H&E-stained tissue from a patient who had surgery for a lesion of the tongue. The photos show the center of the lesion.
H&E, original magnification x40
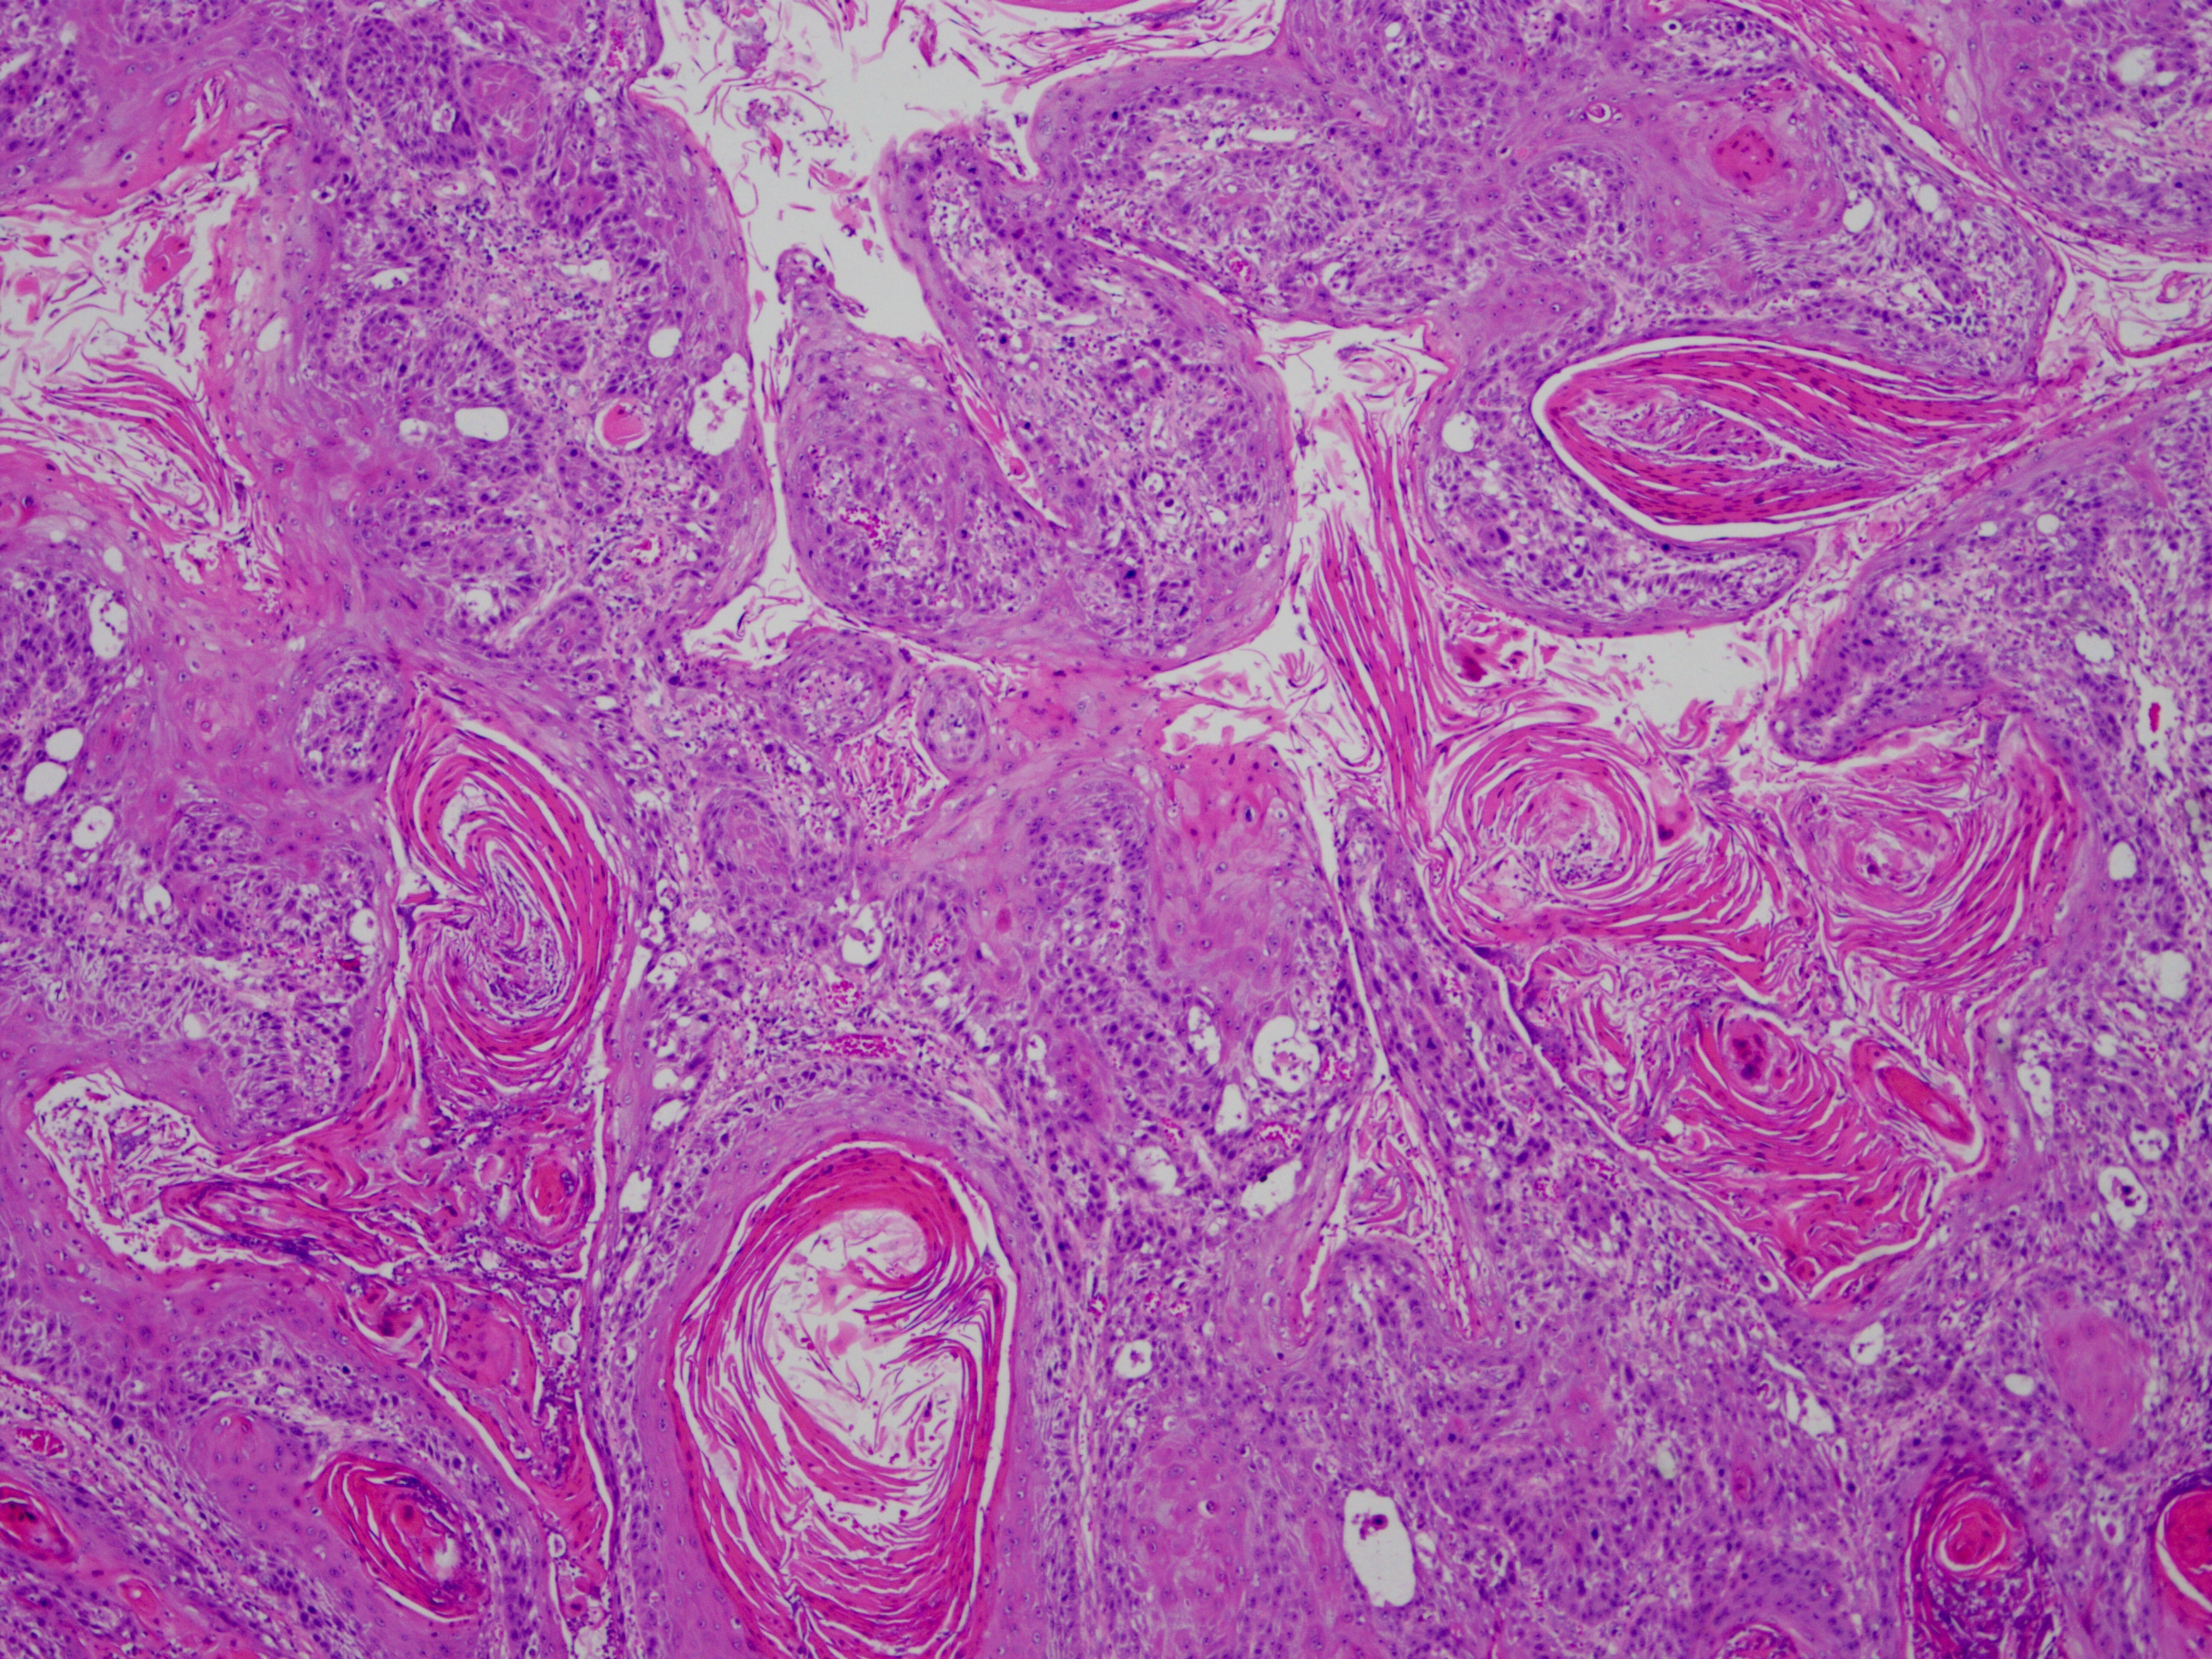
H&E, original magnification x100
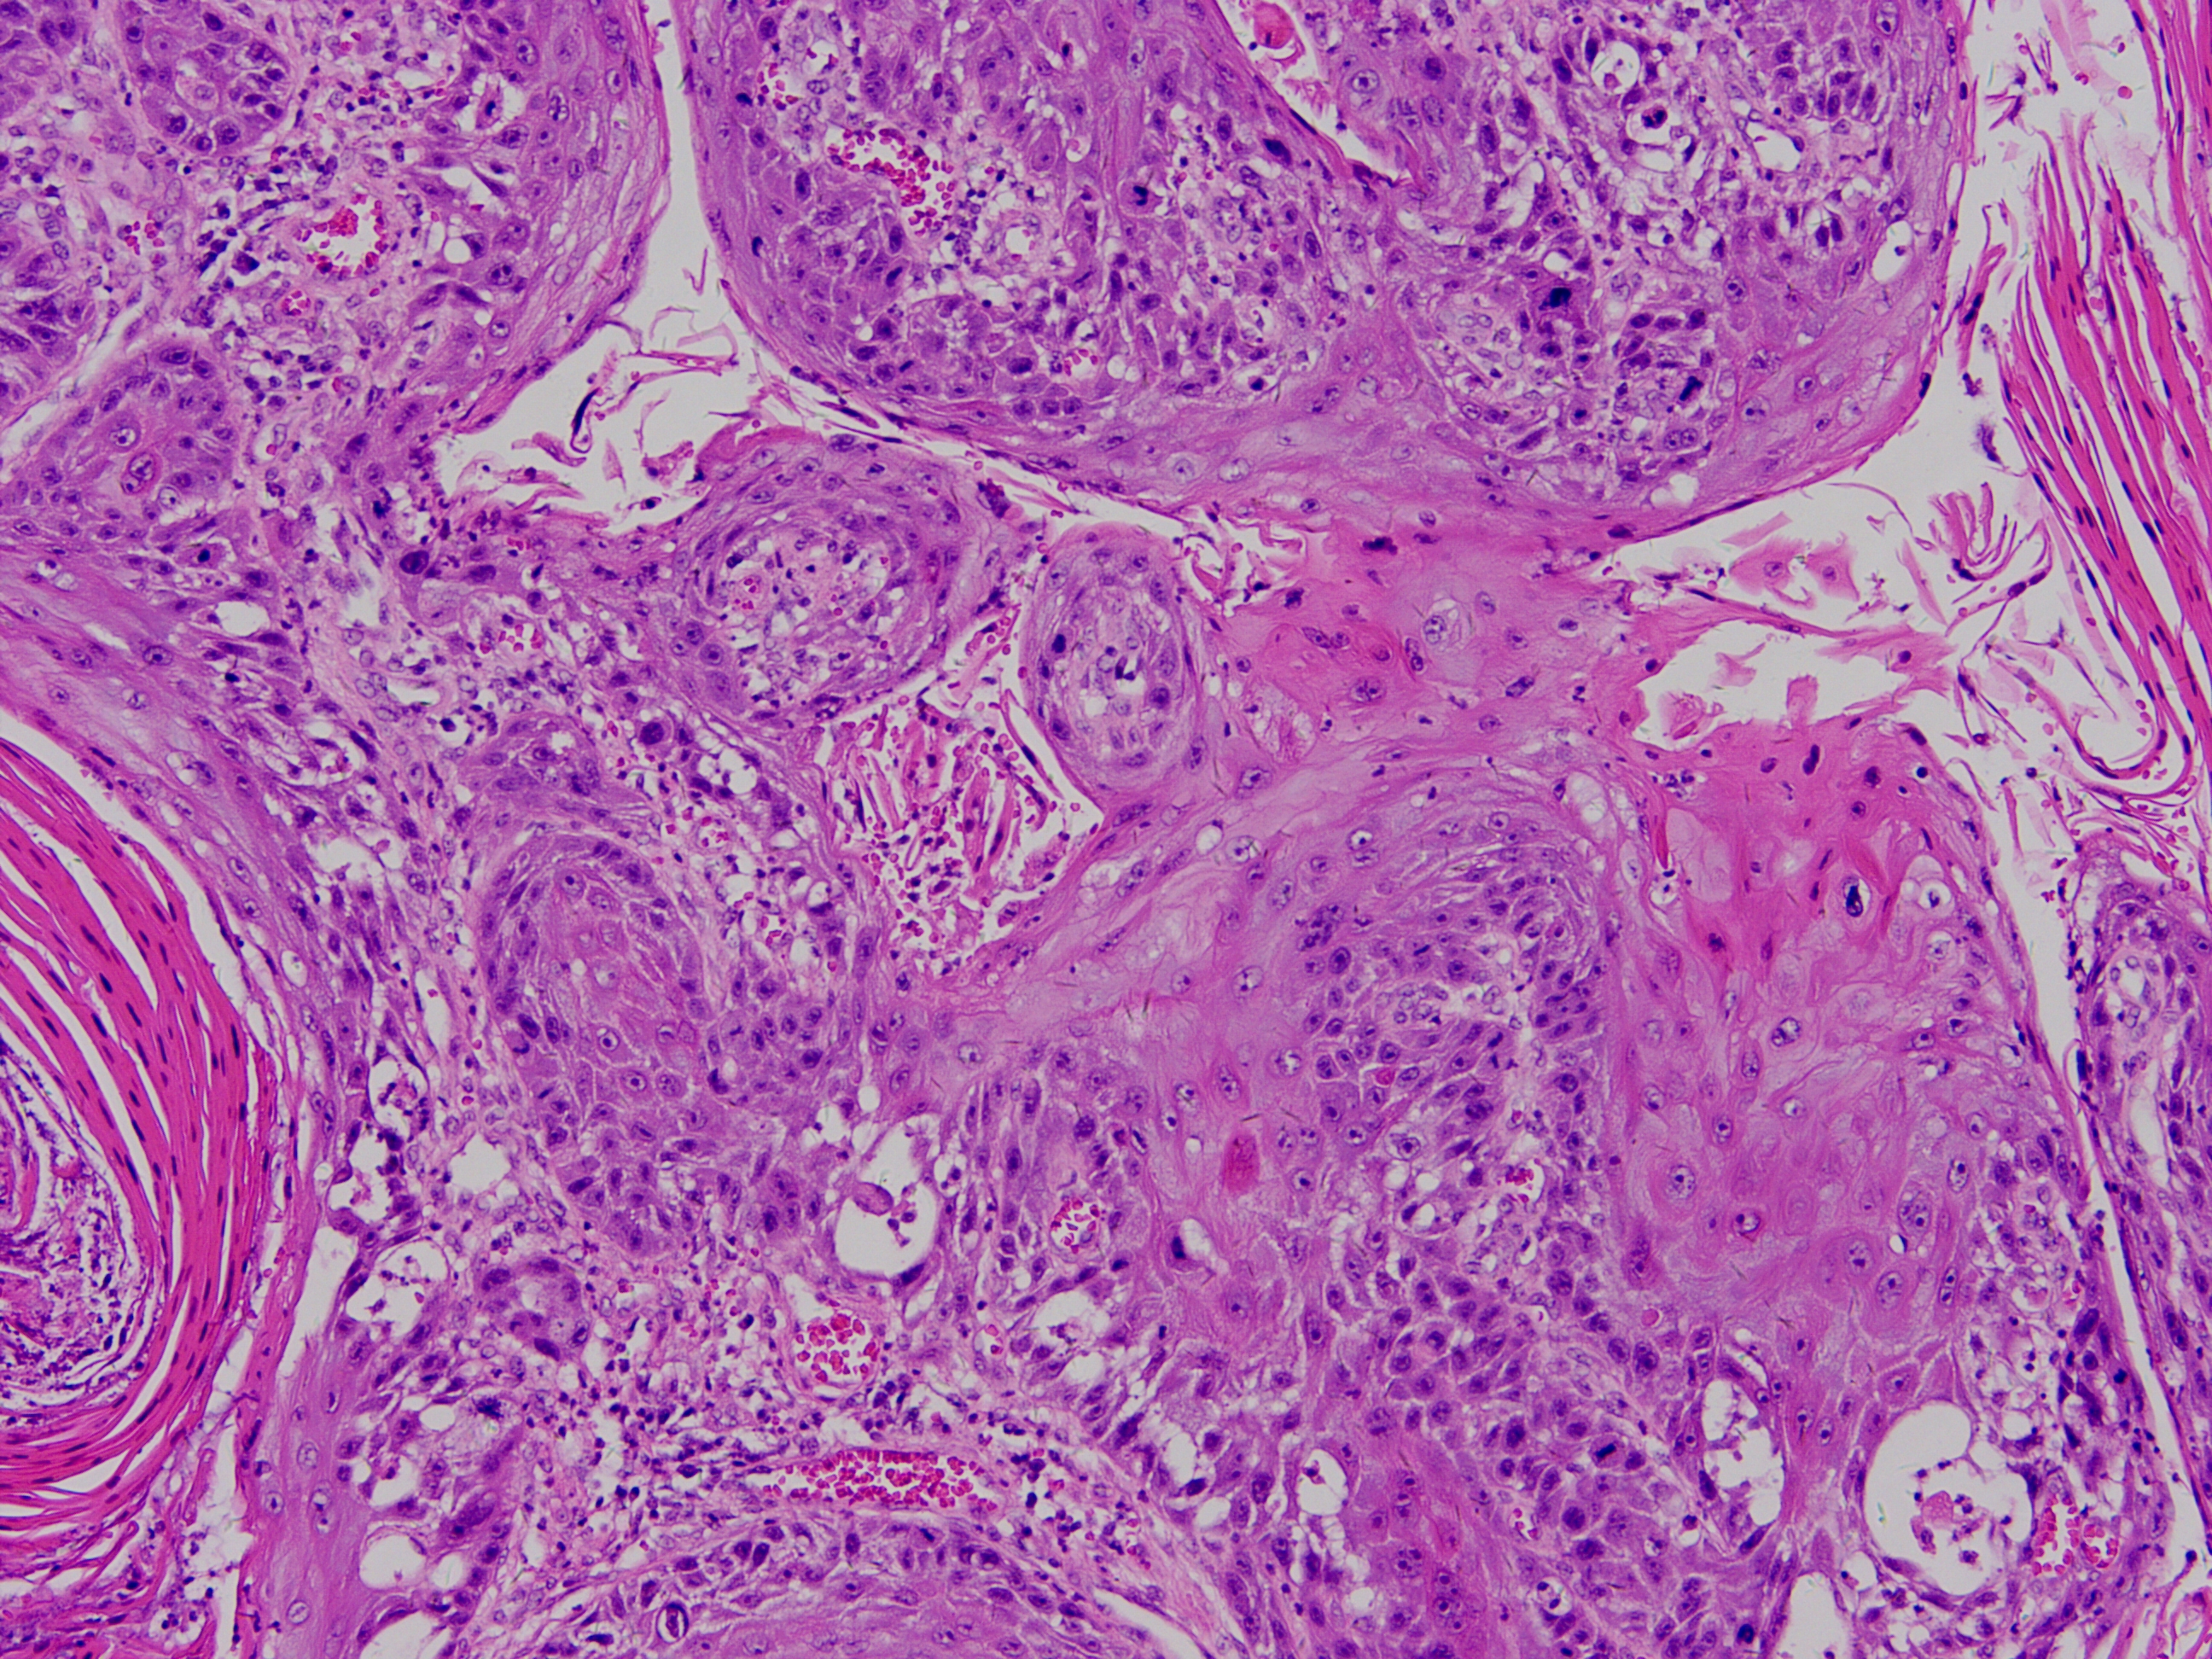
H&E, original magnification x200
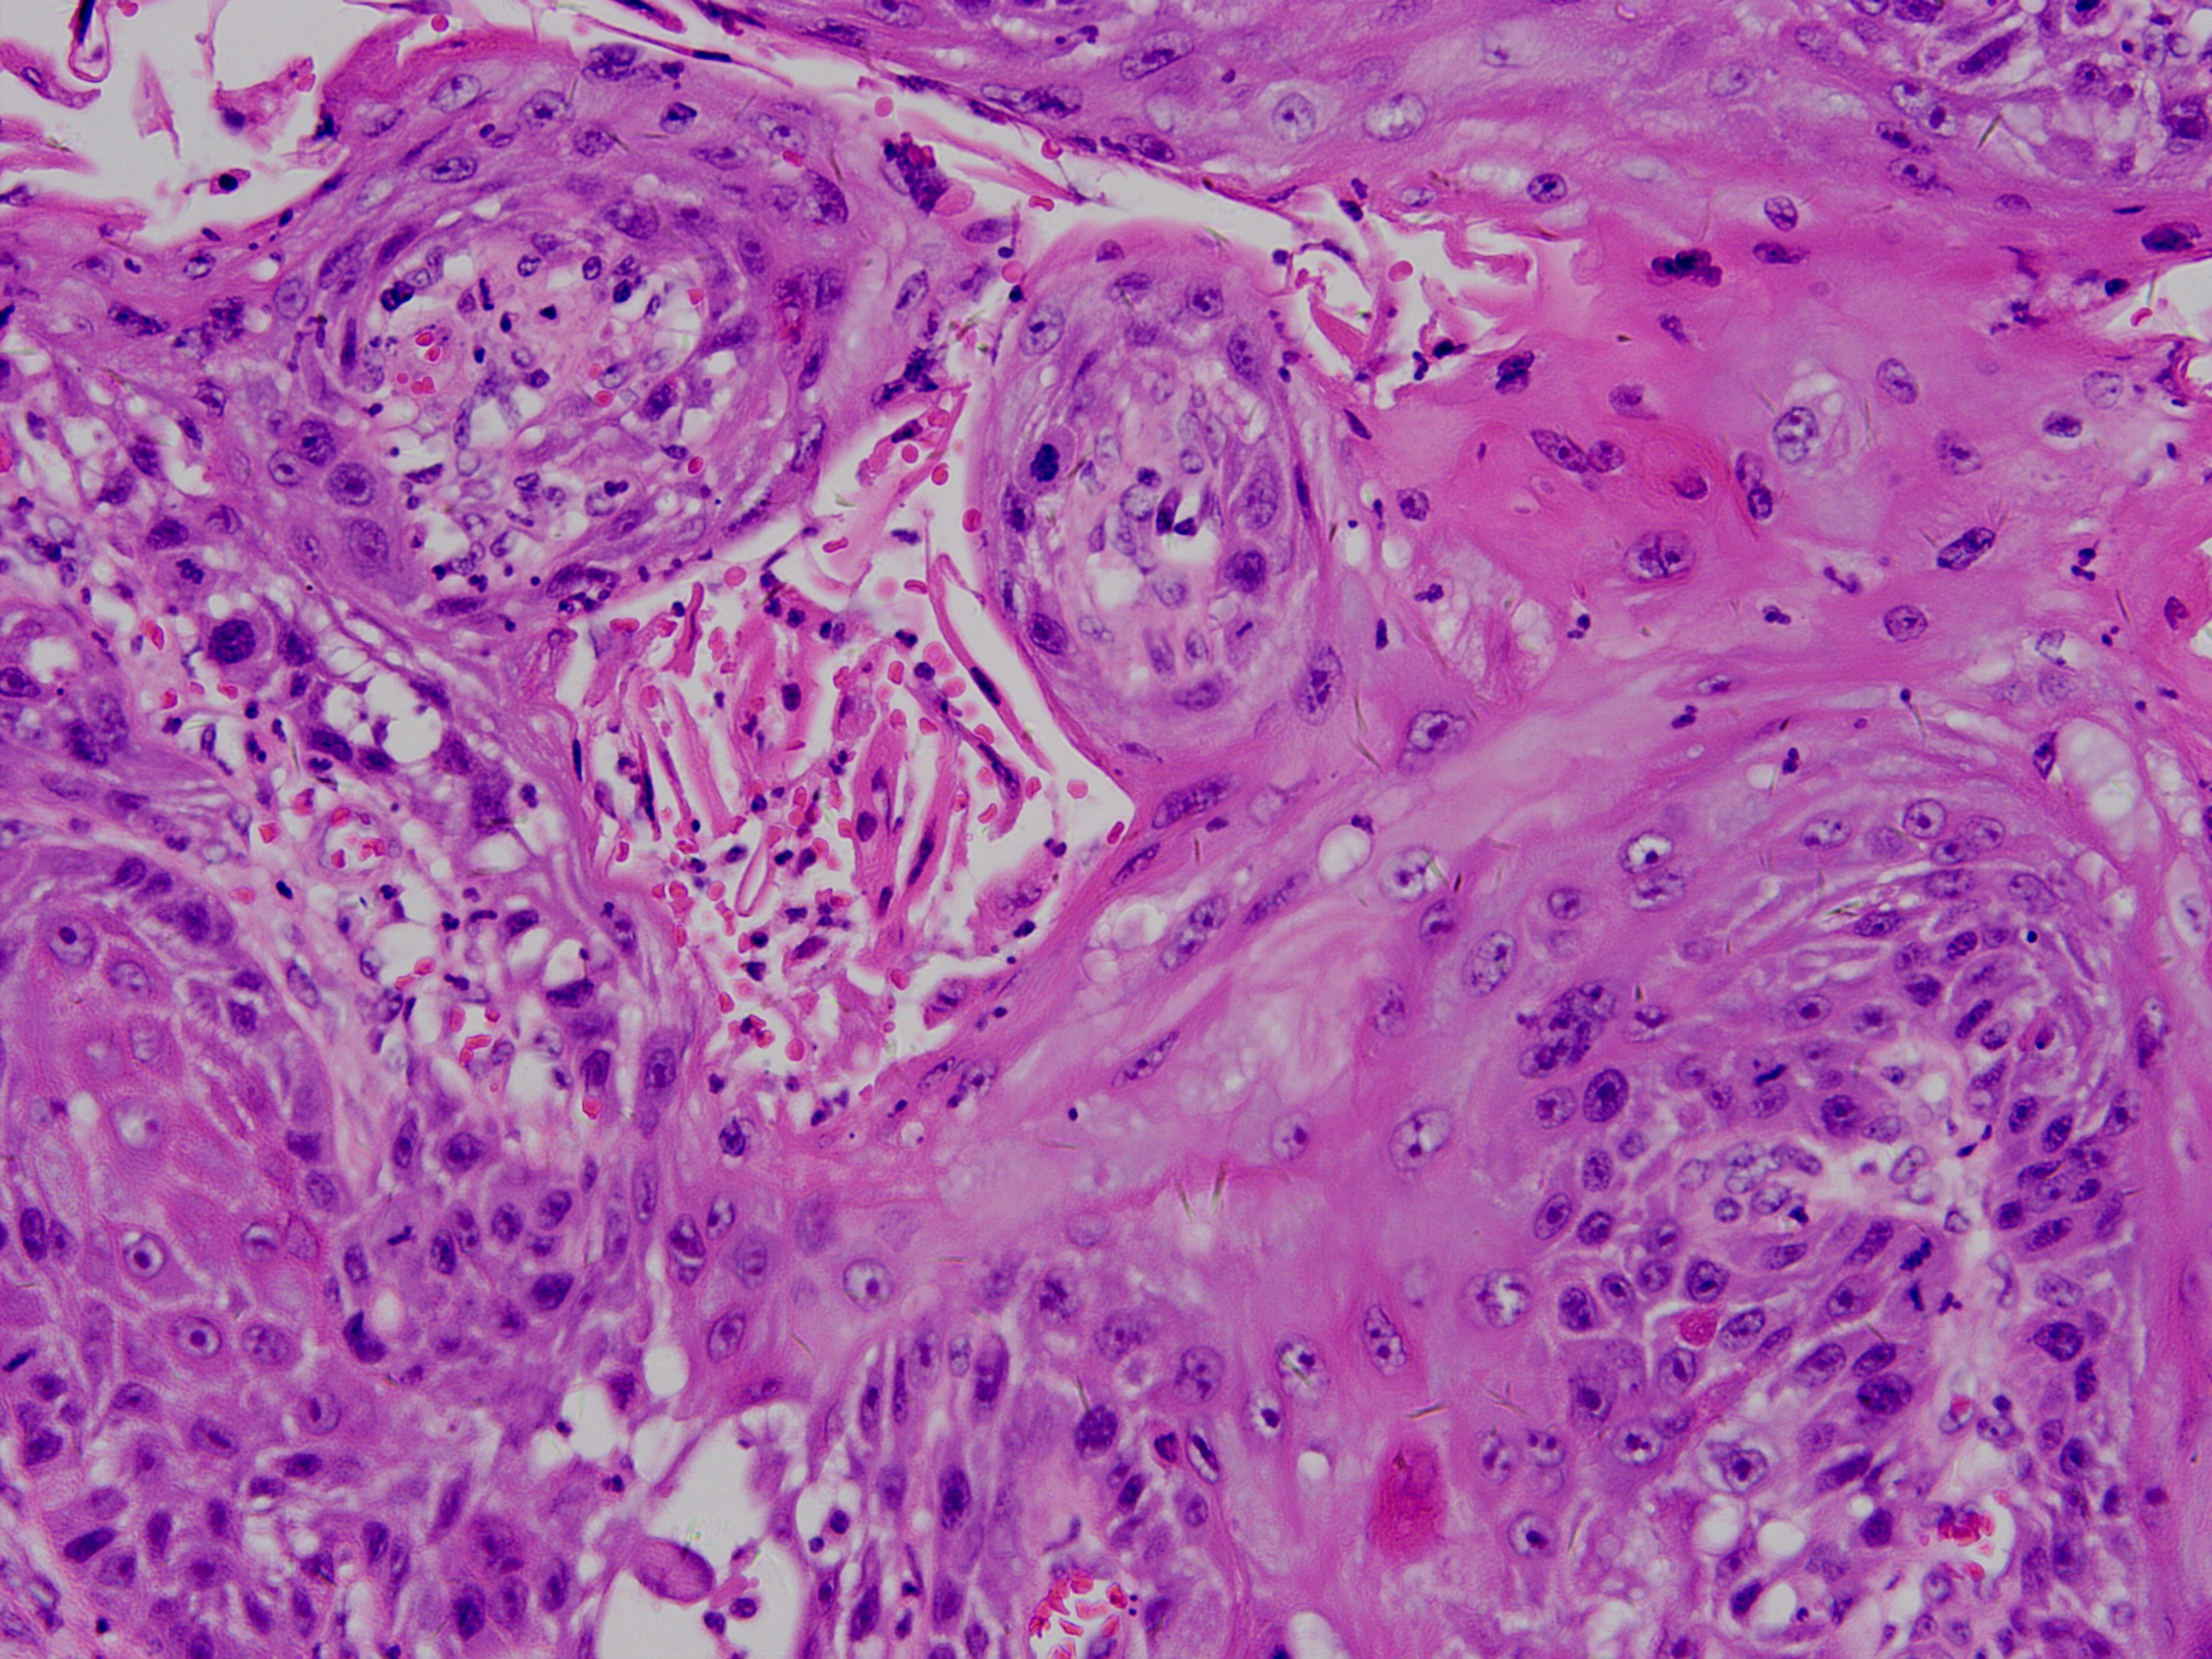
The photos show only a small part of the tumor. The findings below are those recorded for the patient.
Diagnosis: squamous cell carcinoma
Differentiation: moderately differentiated
Intravascular tumor emboli: not recorded
Perineural invasion: not recorded
Metastasis to head and neck lymph nodes: not recorded
Surgical margin: clear of tumor